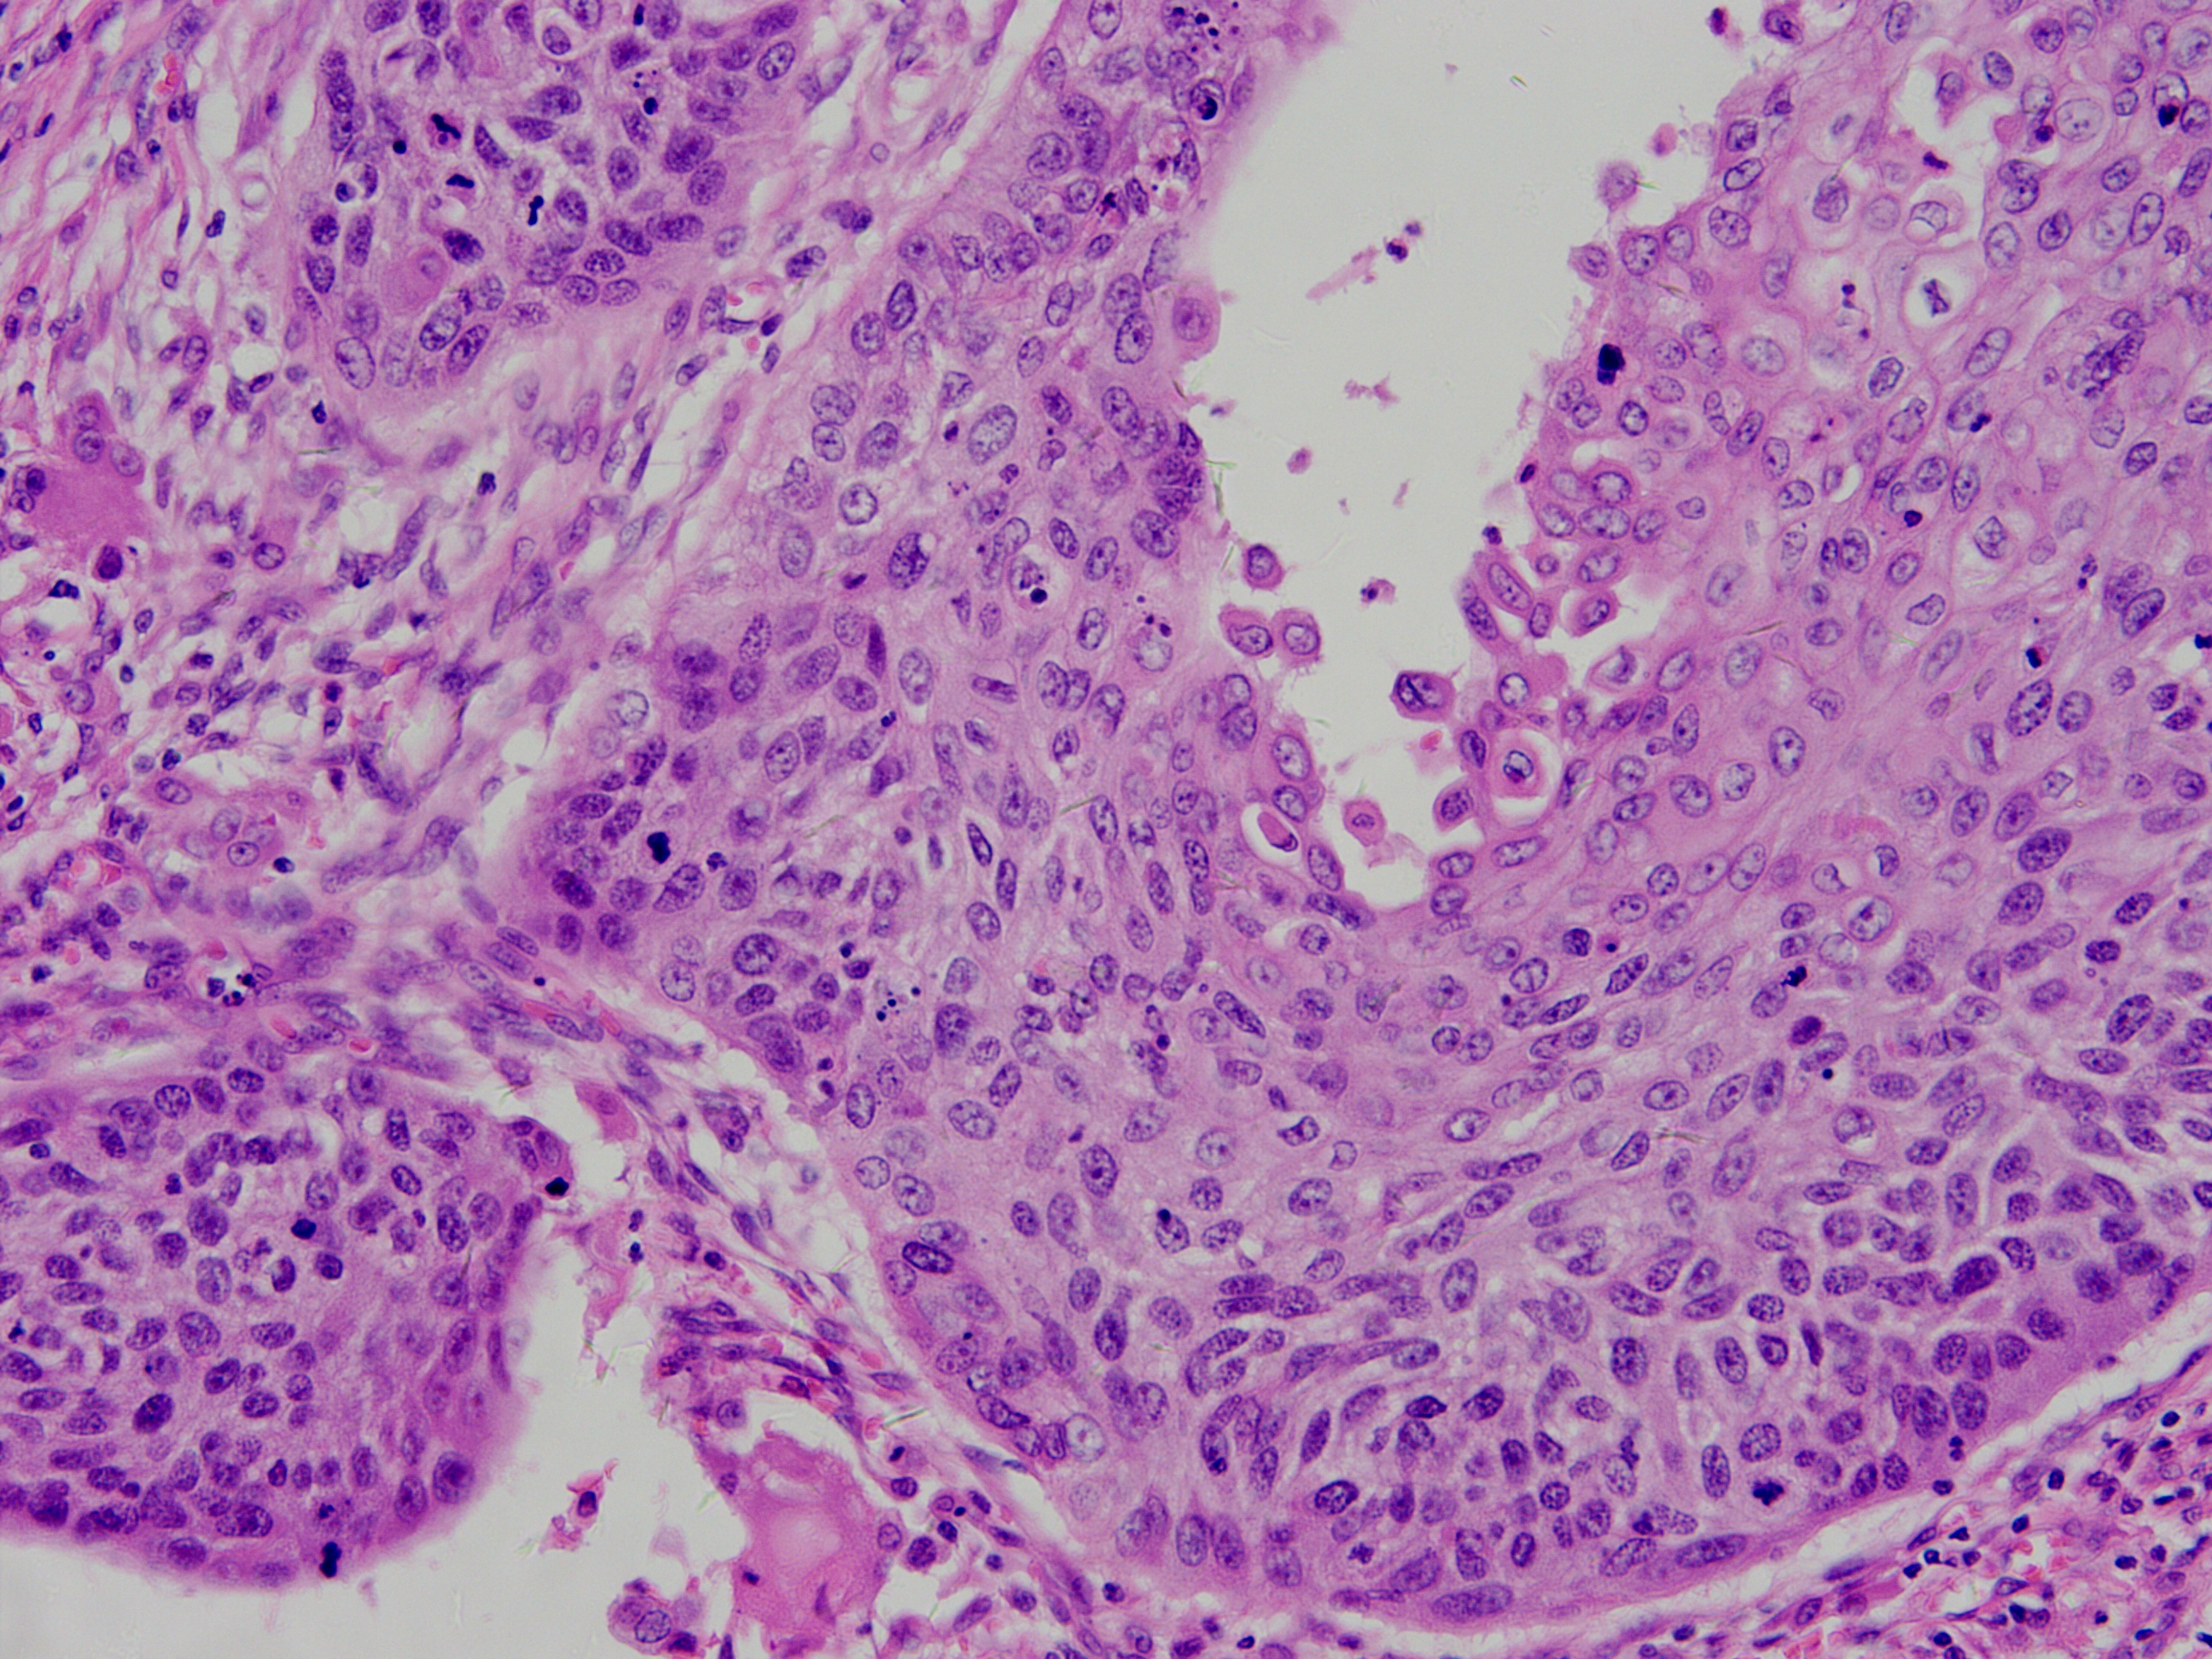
Figure 1. H&E, 20× objective.
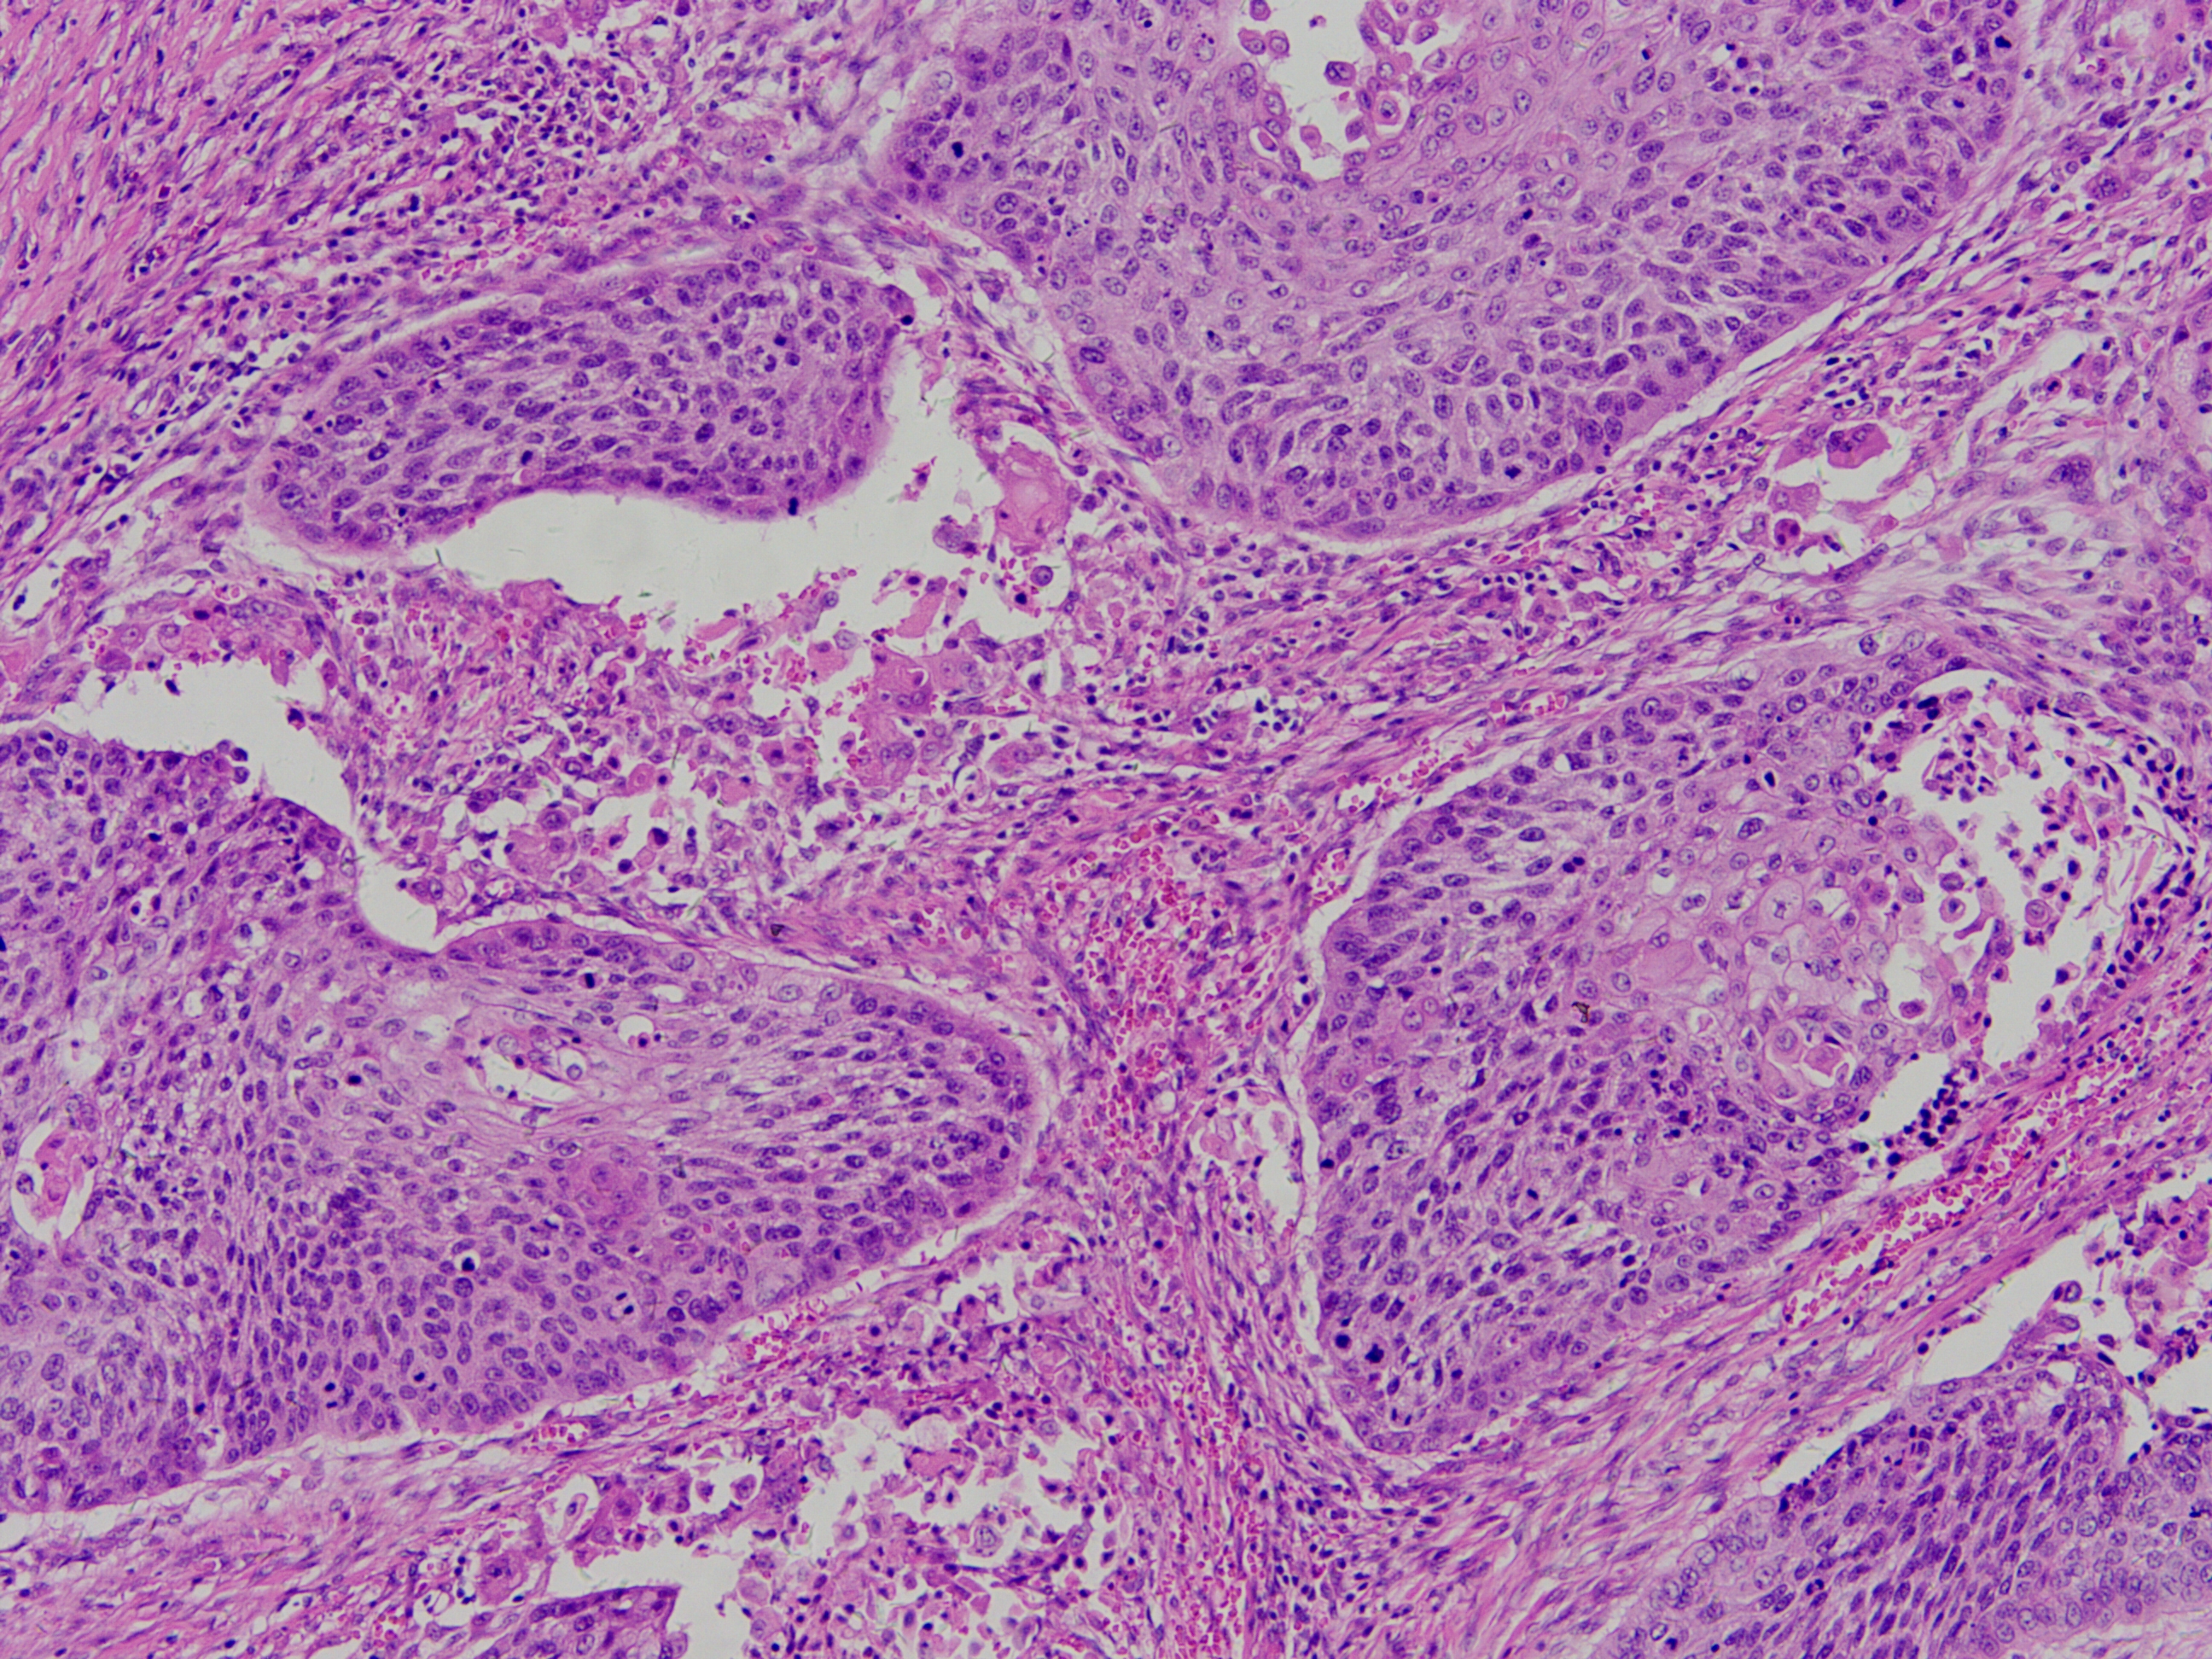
Figure 2. H&E, 10× objective.
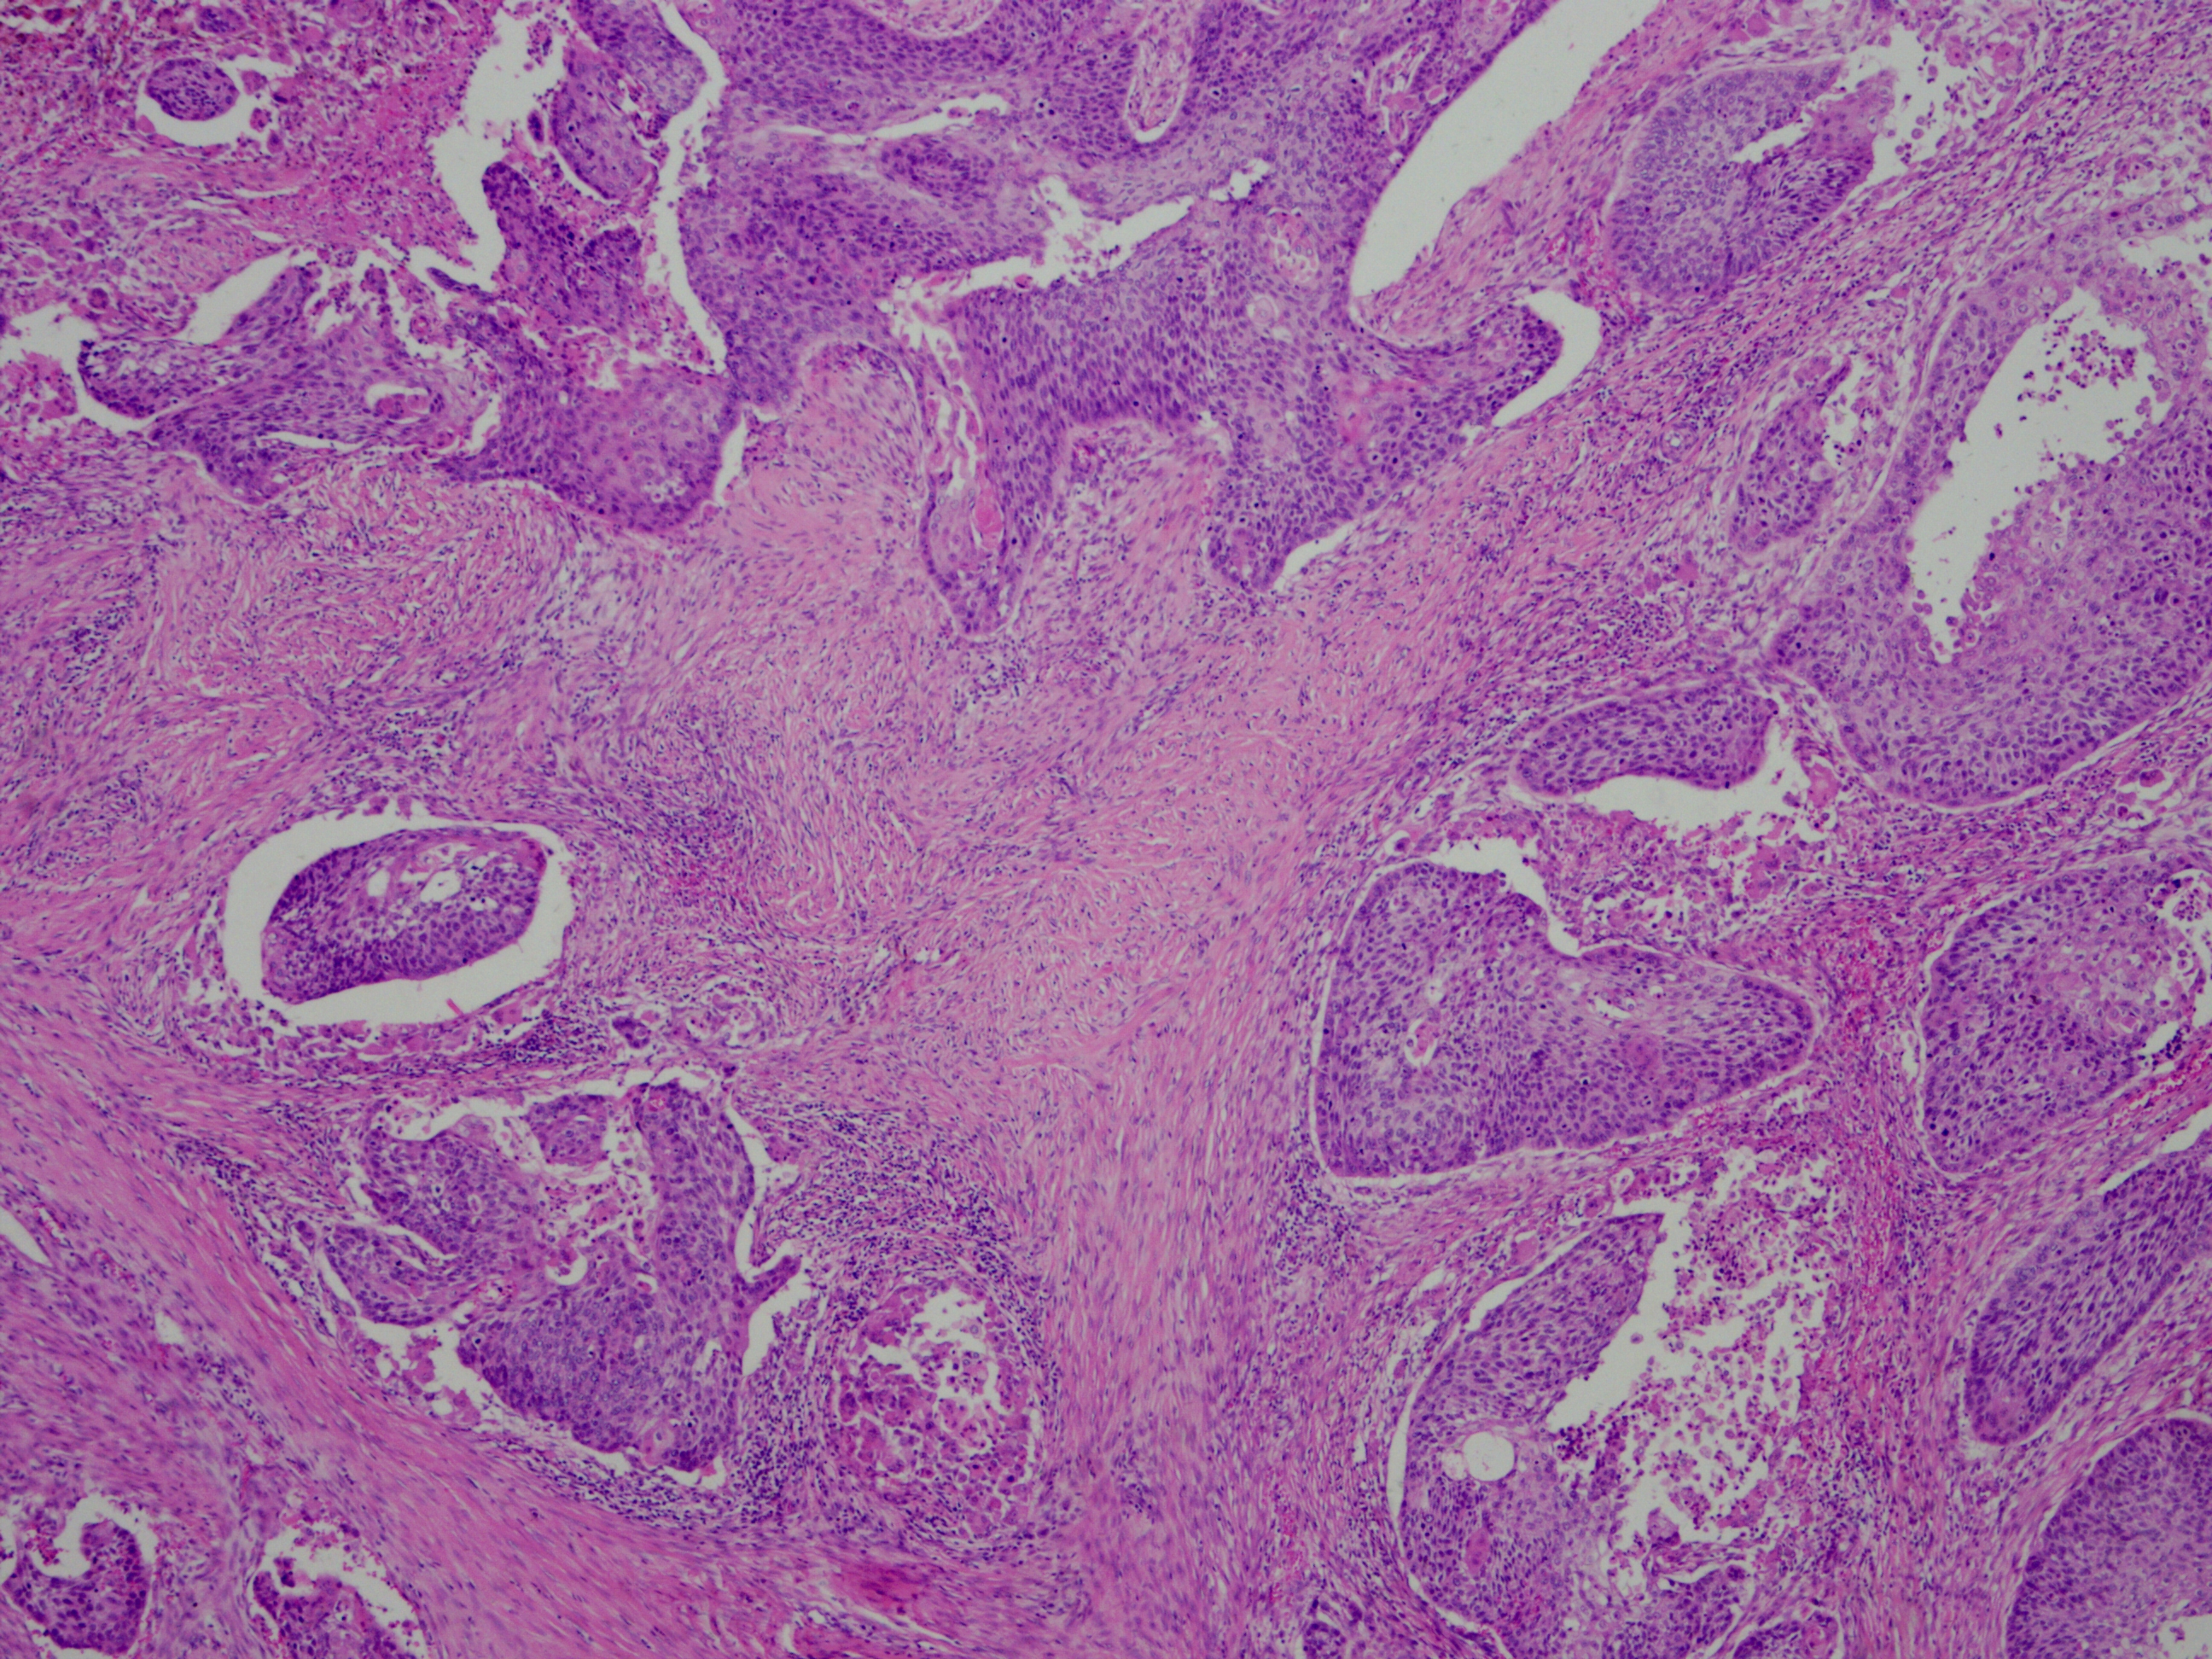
Figure 3. H&E, 4× objective.
Histology of a lesion of the mouth or throat (H&E). The pathologist photographed the core of the tumor.
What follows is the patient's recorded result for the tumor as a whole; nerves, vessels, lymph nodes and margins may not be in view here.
Pathology gave a diagnosis of squamous cell carcinoma (SCC), well differentiated. The record does not list intravascular tumor emboli, perineural invasion or metastasis to head and neck lymph nodes. The surgical margin was recorded as negative.